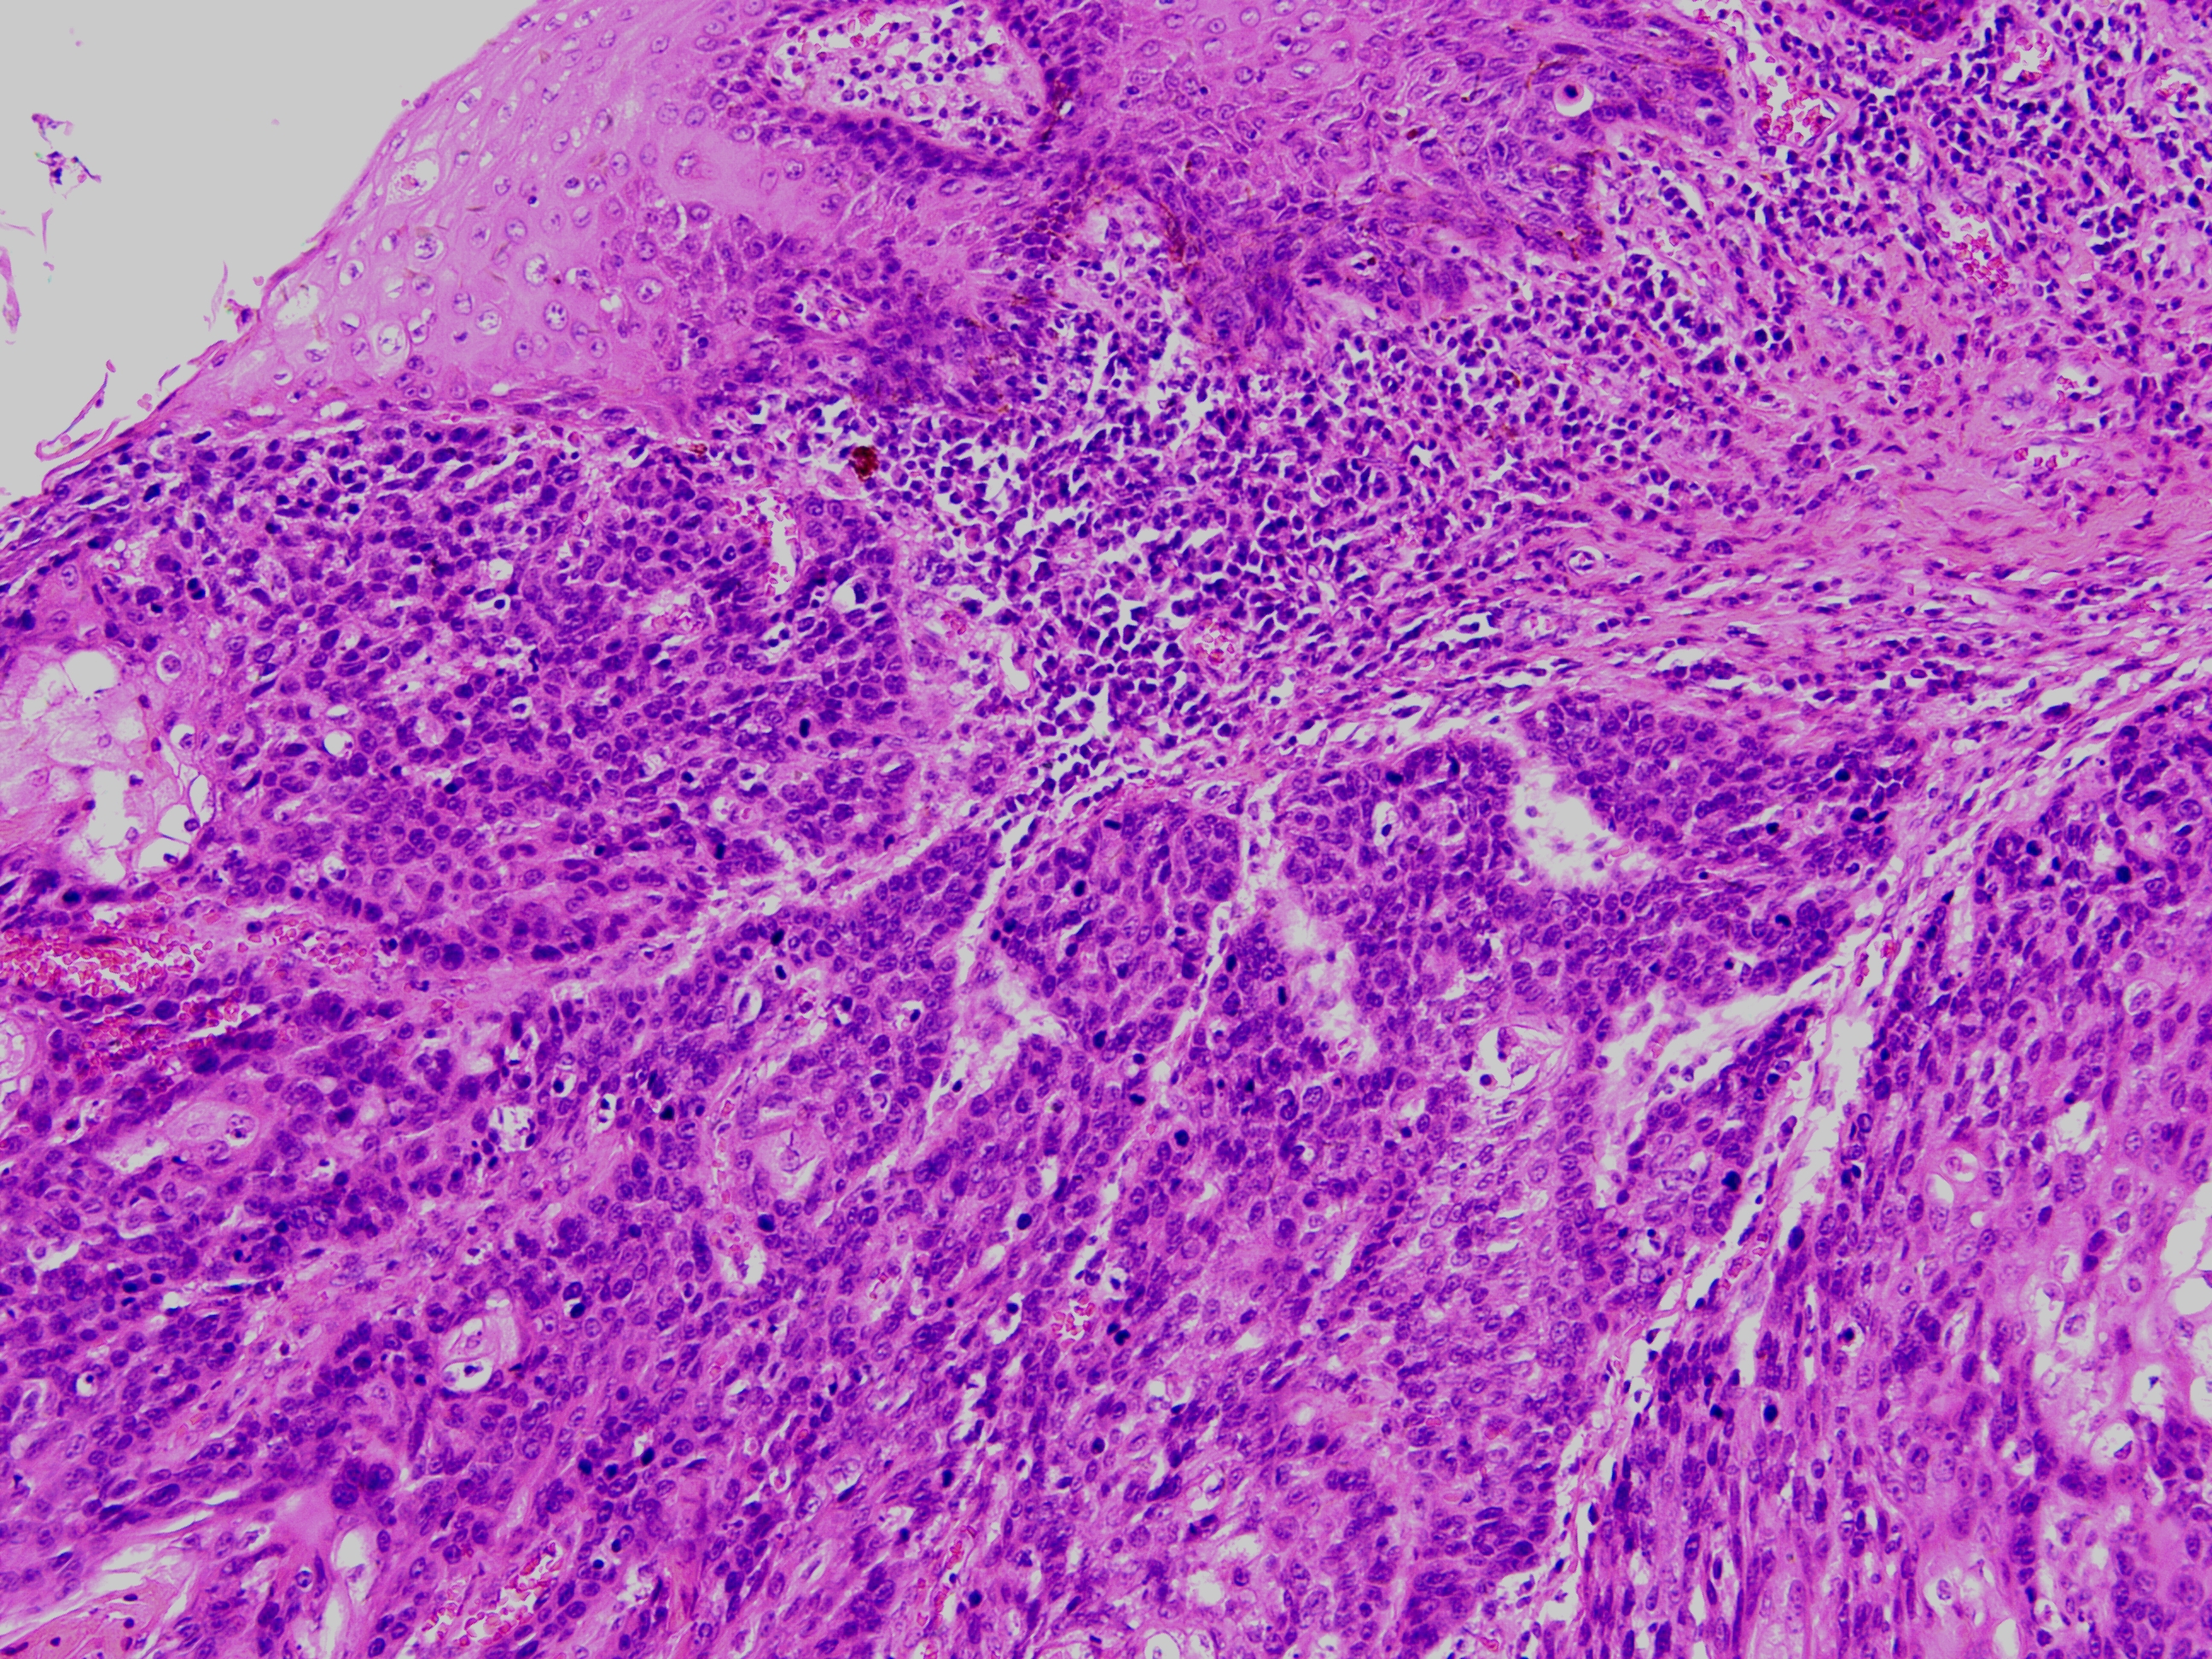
Image 1: H&E stain, 10× objective.
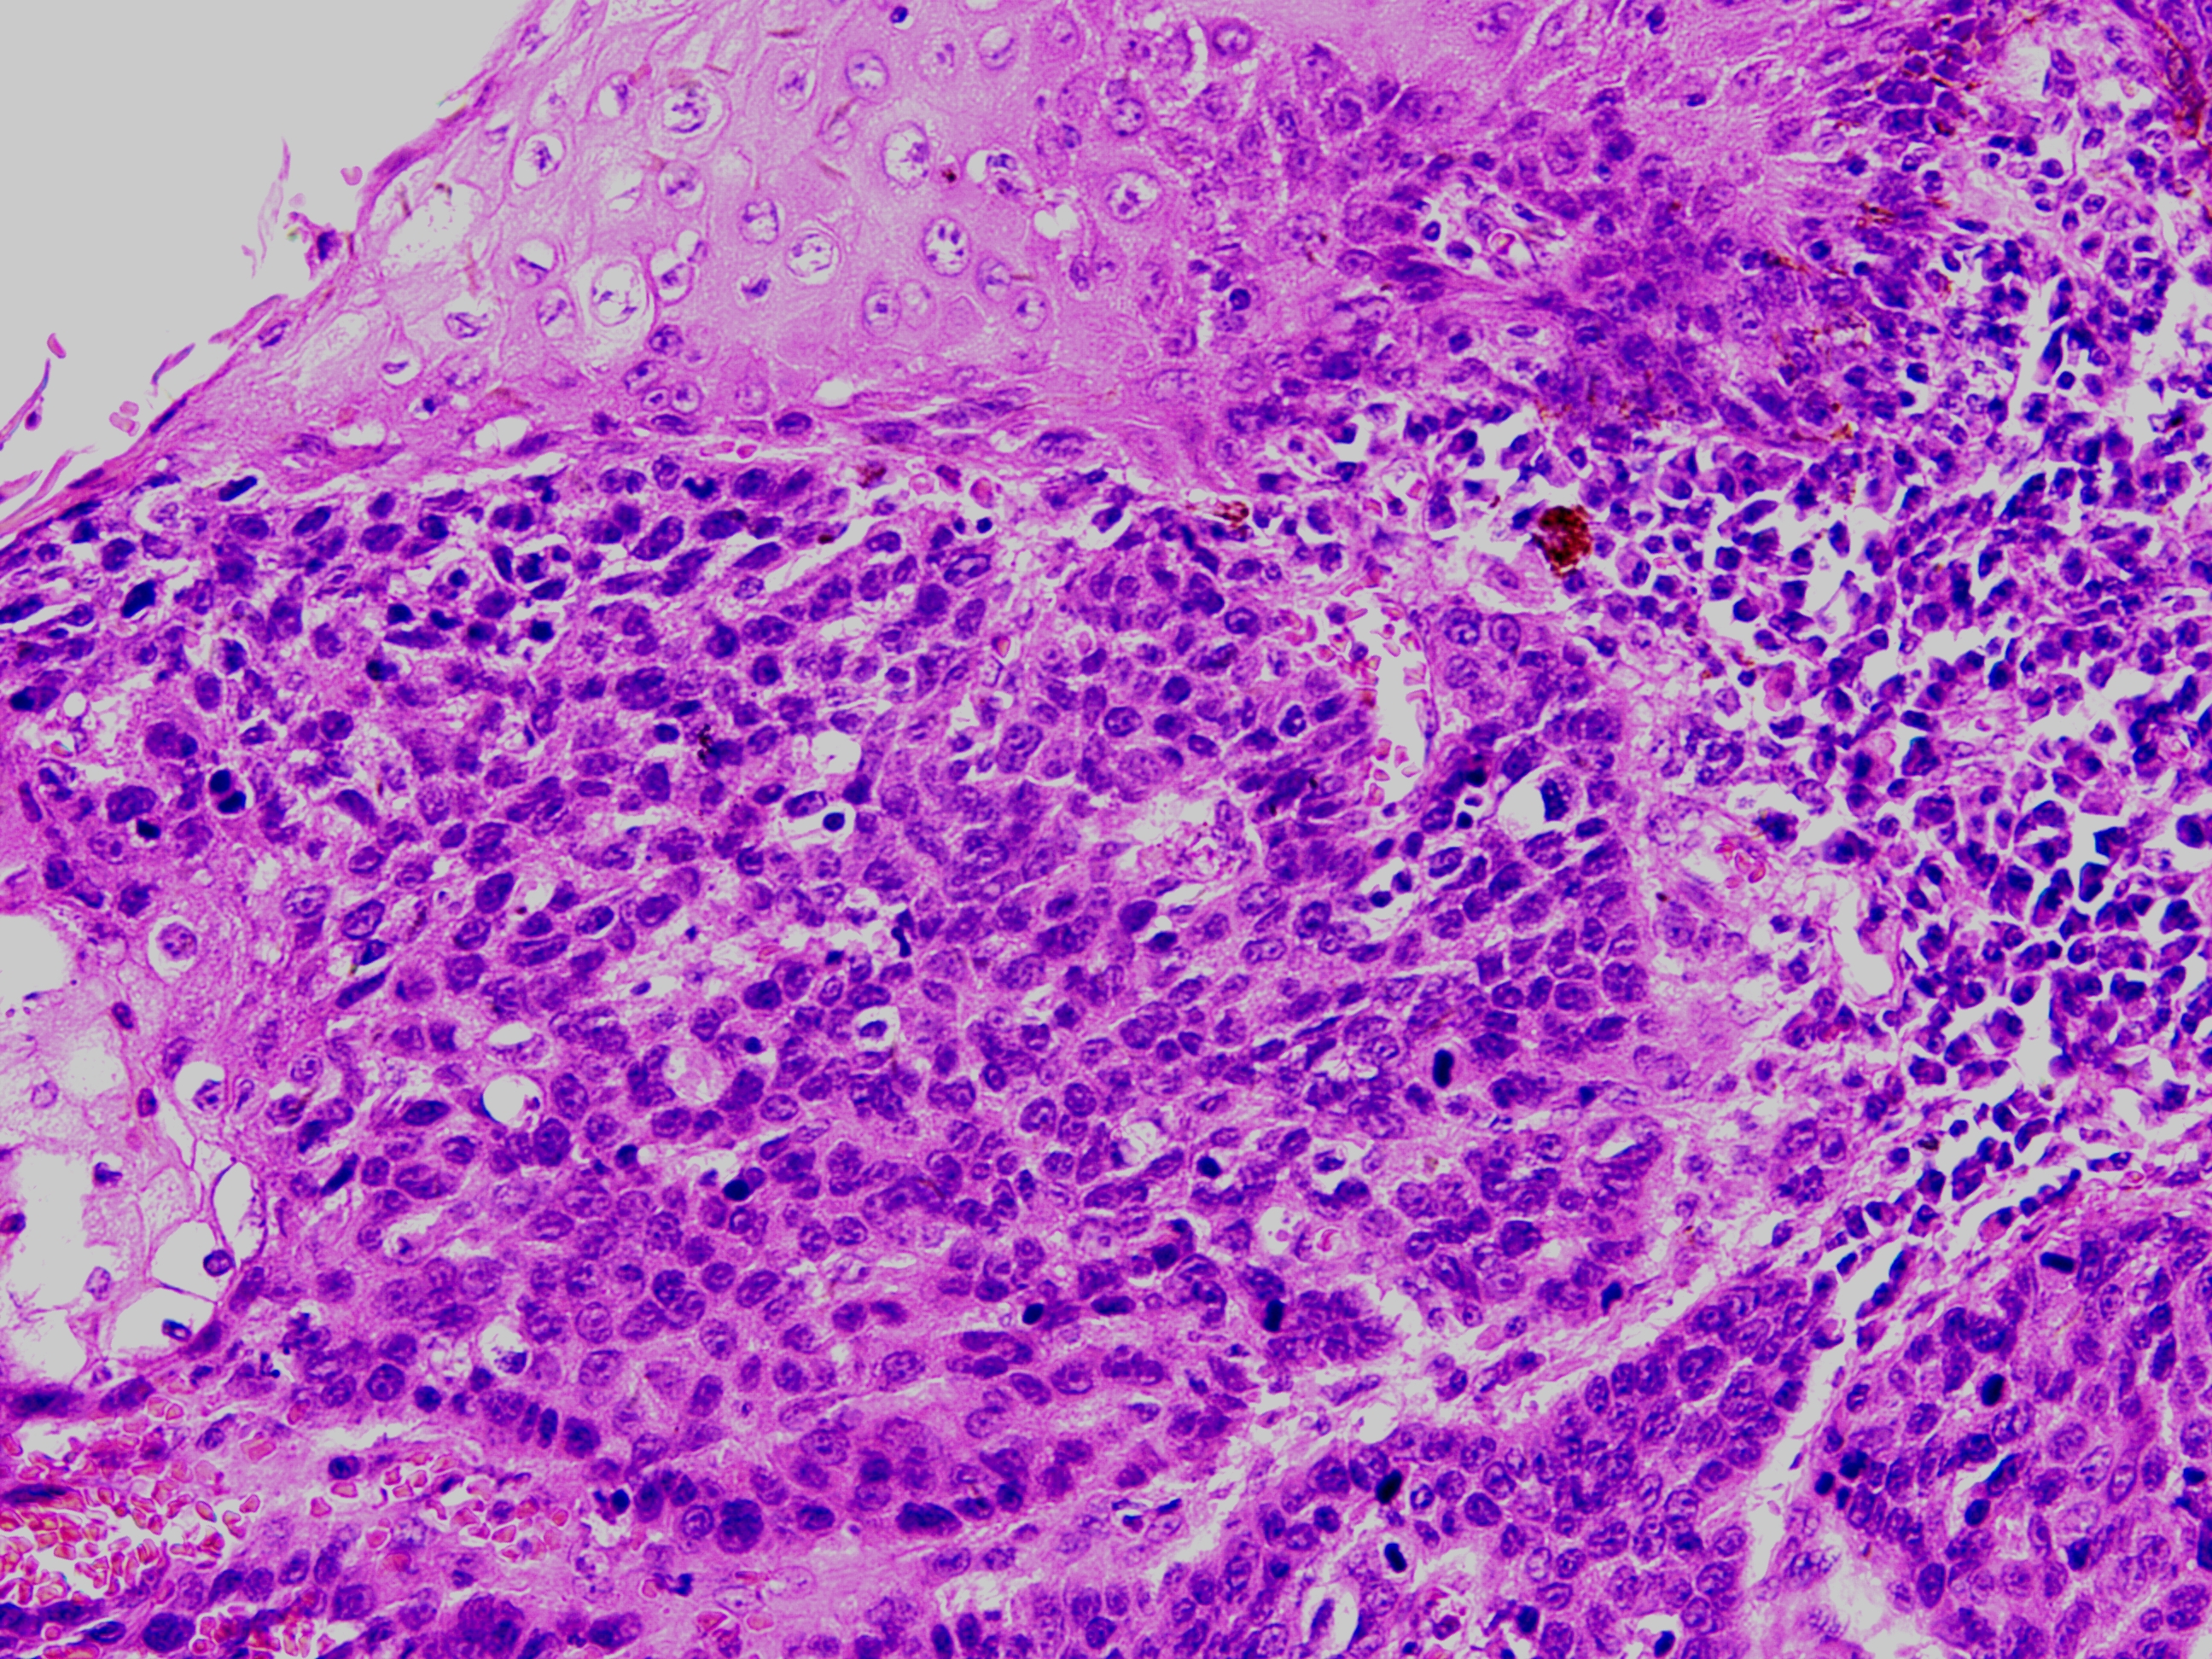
Image 2: H&E stain, 20× objective.
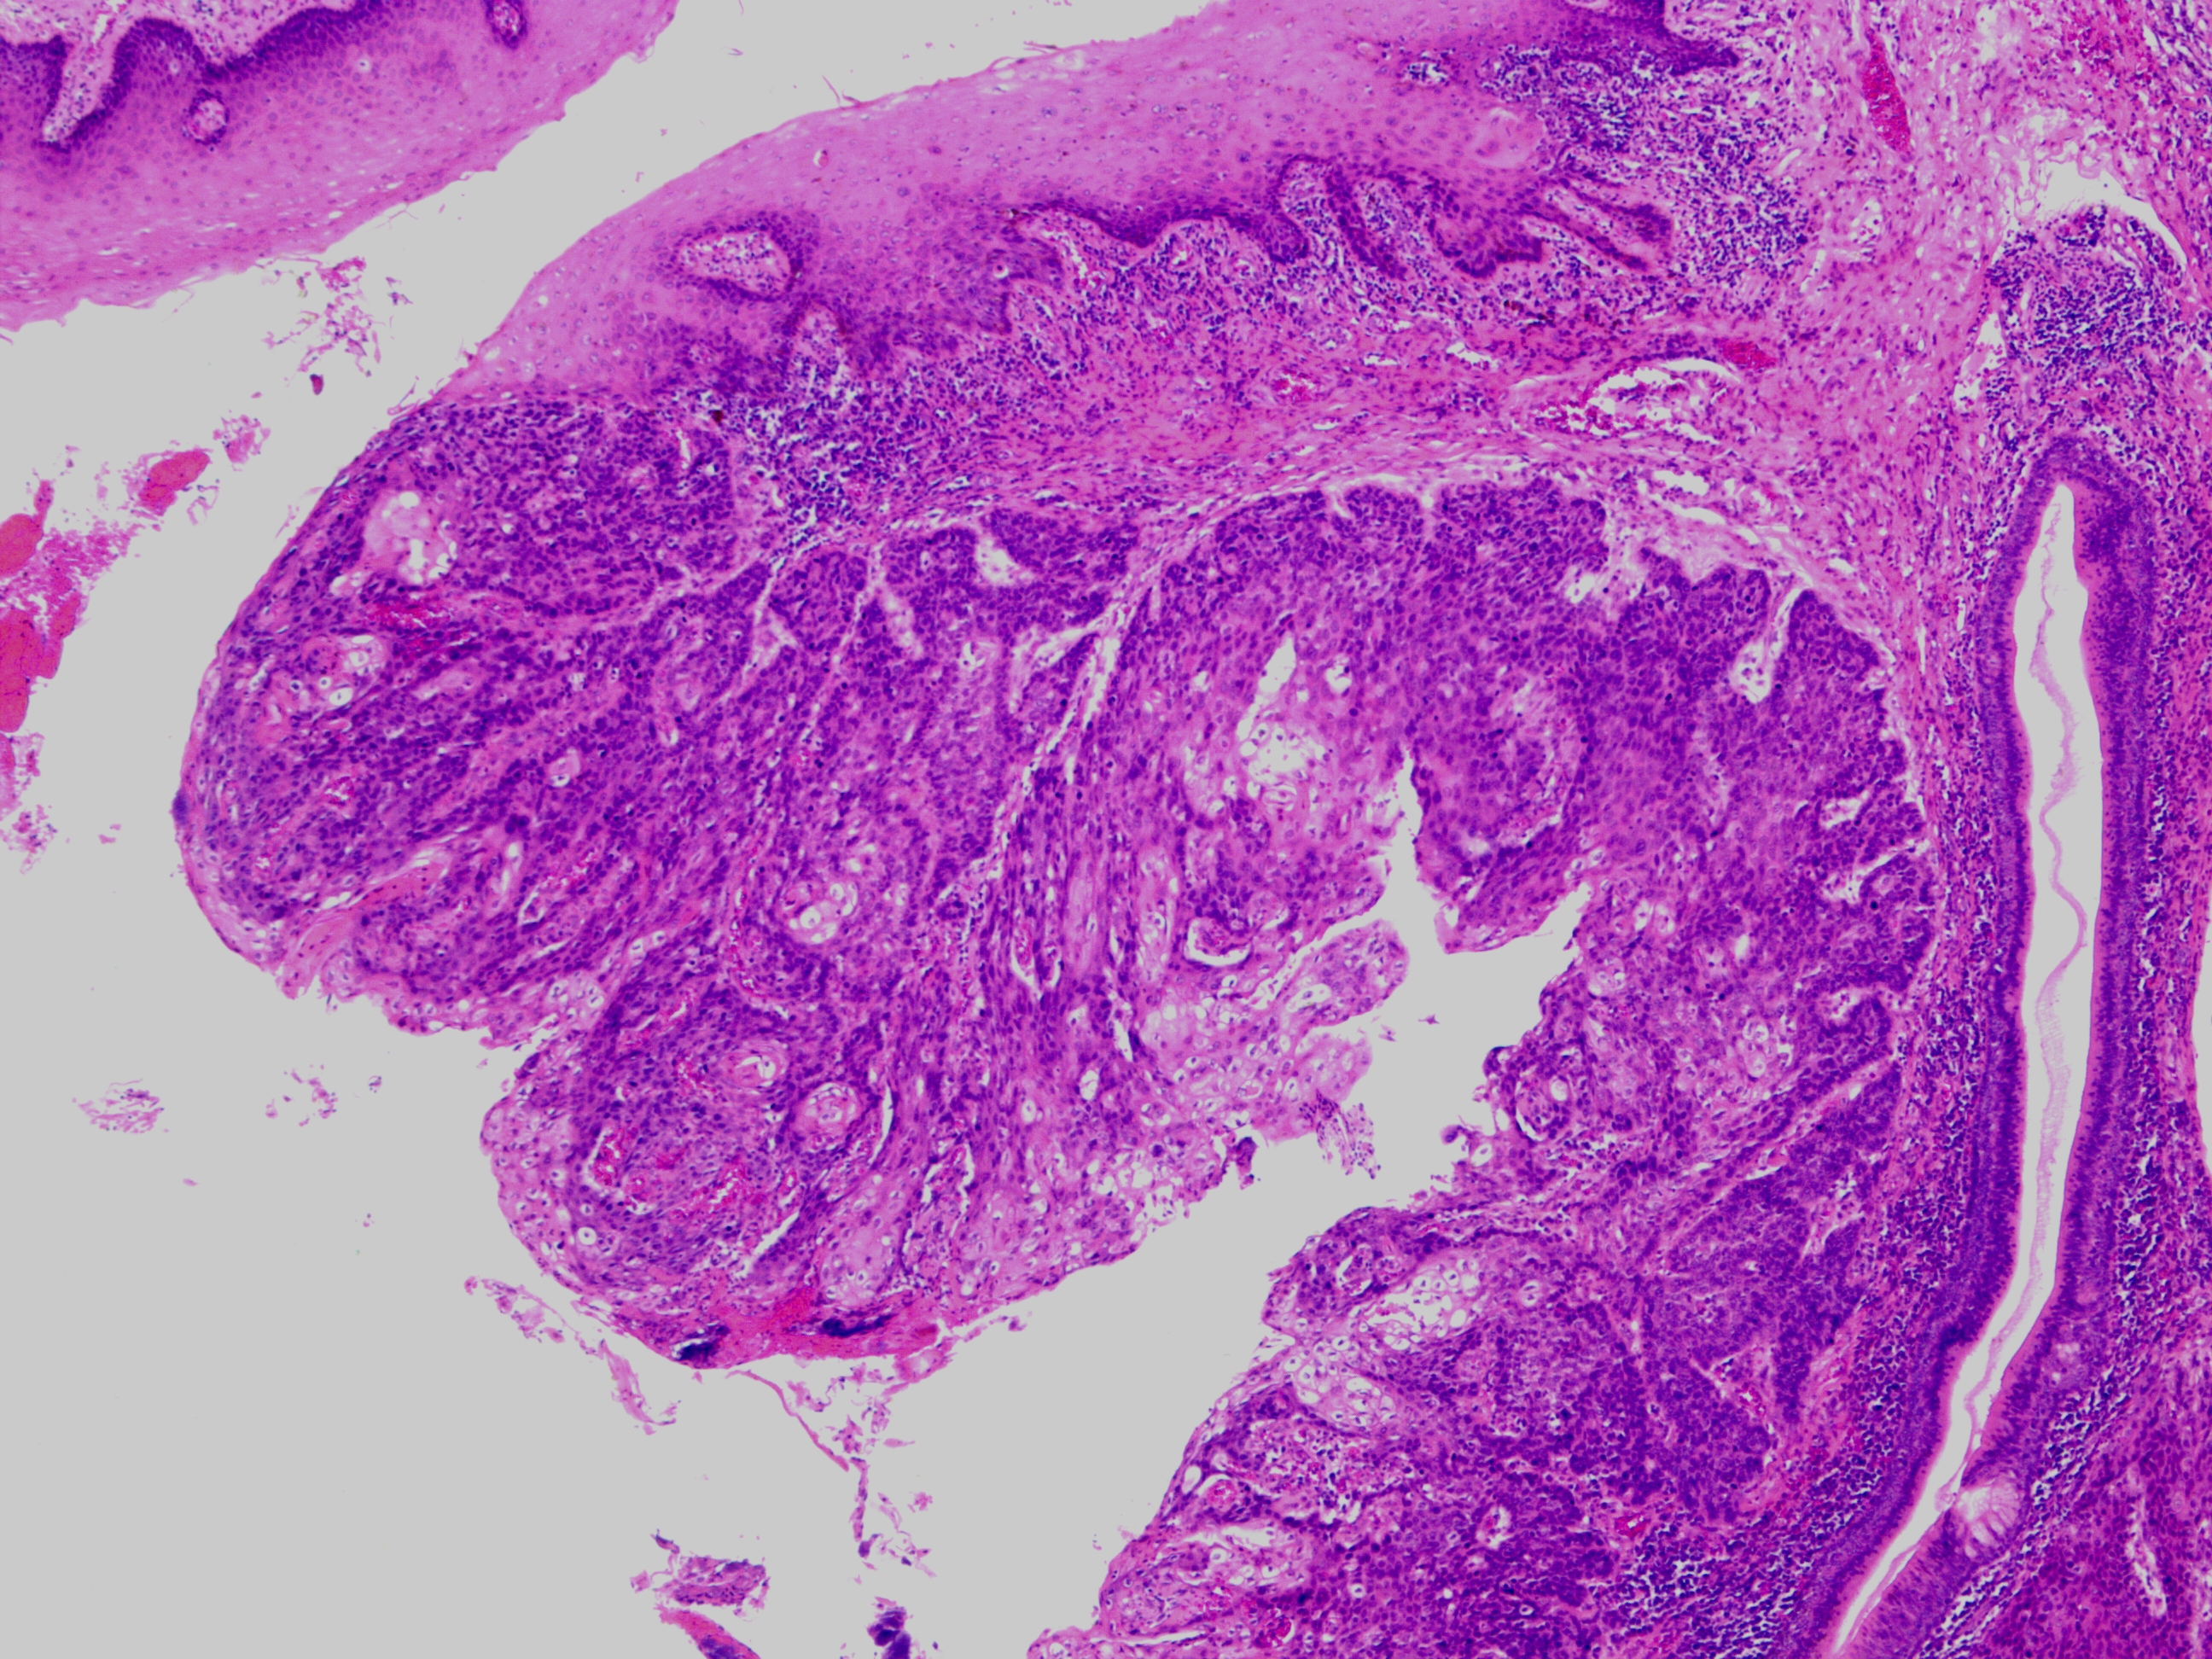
Image 3: H&E stain, 4× objective.
Three views of one area: a lesion removed from the gingiva or jaw, stained with H&E, showing the lesion.
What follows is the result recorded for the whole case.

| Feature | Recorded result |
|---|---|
| Diagnosis | squamous cell carcinoma |
| Tumor differentiation | well differentiated |